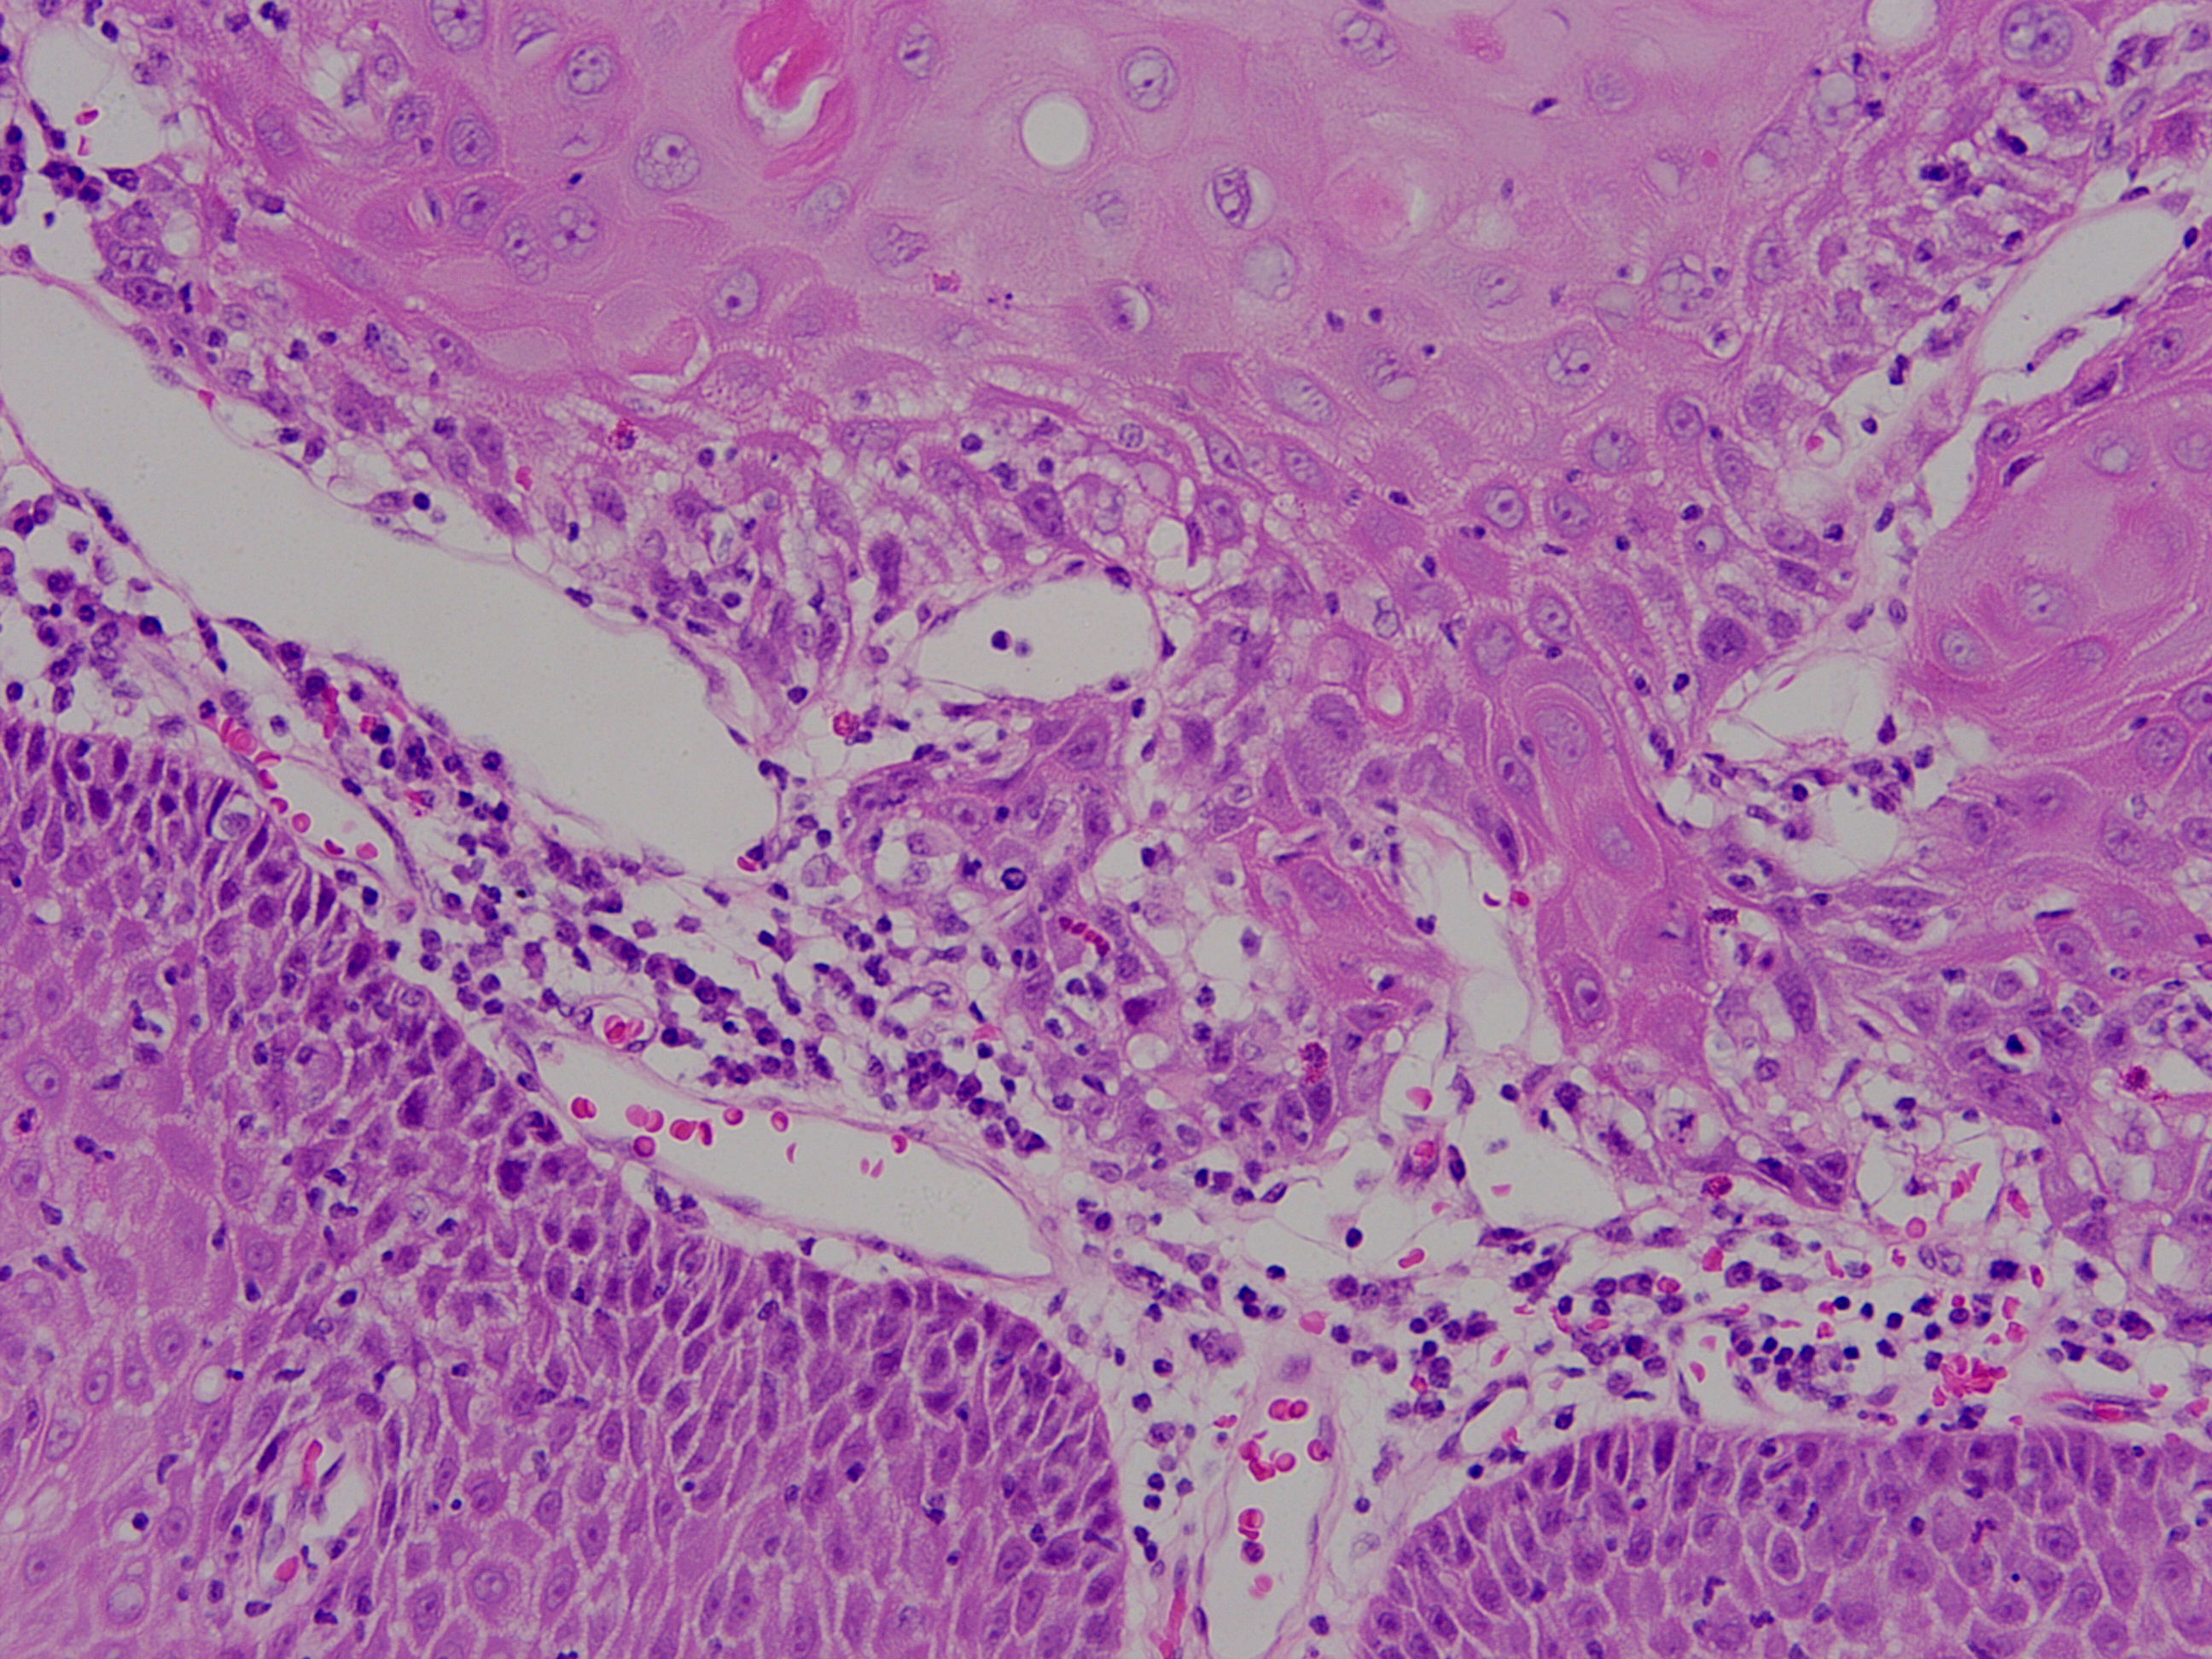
Figure 1. H&E, 20× objective.
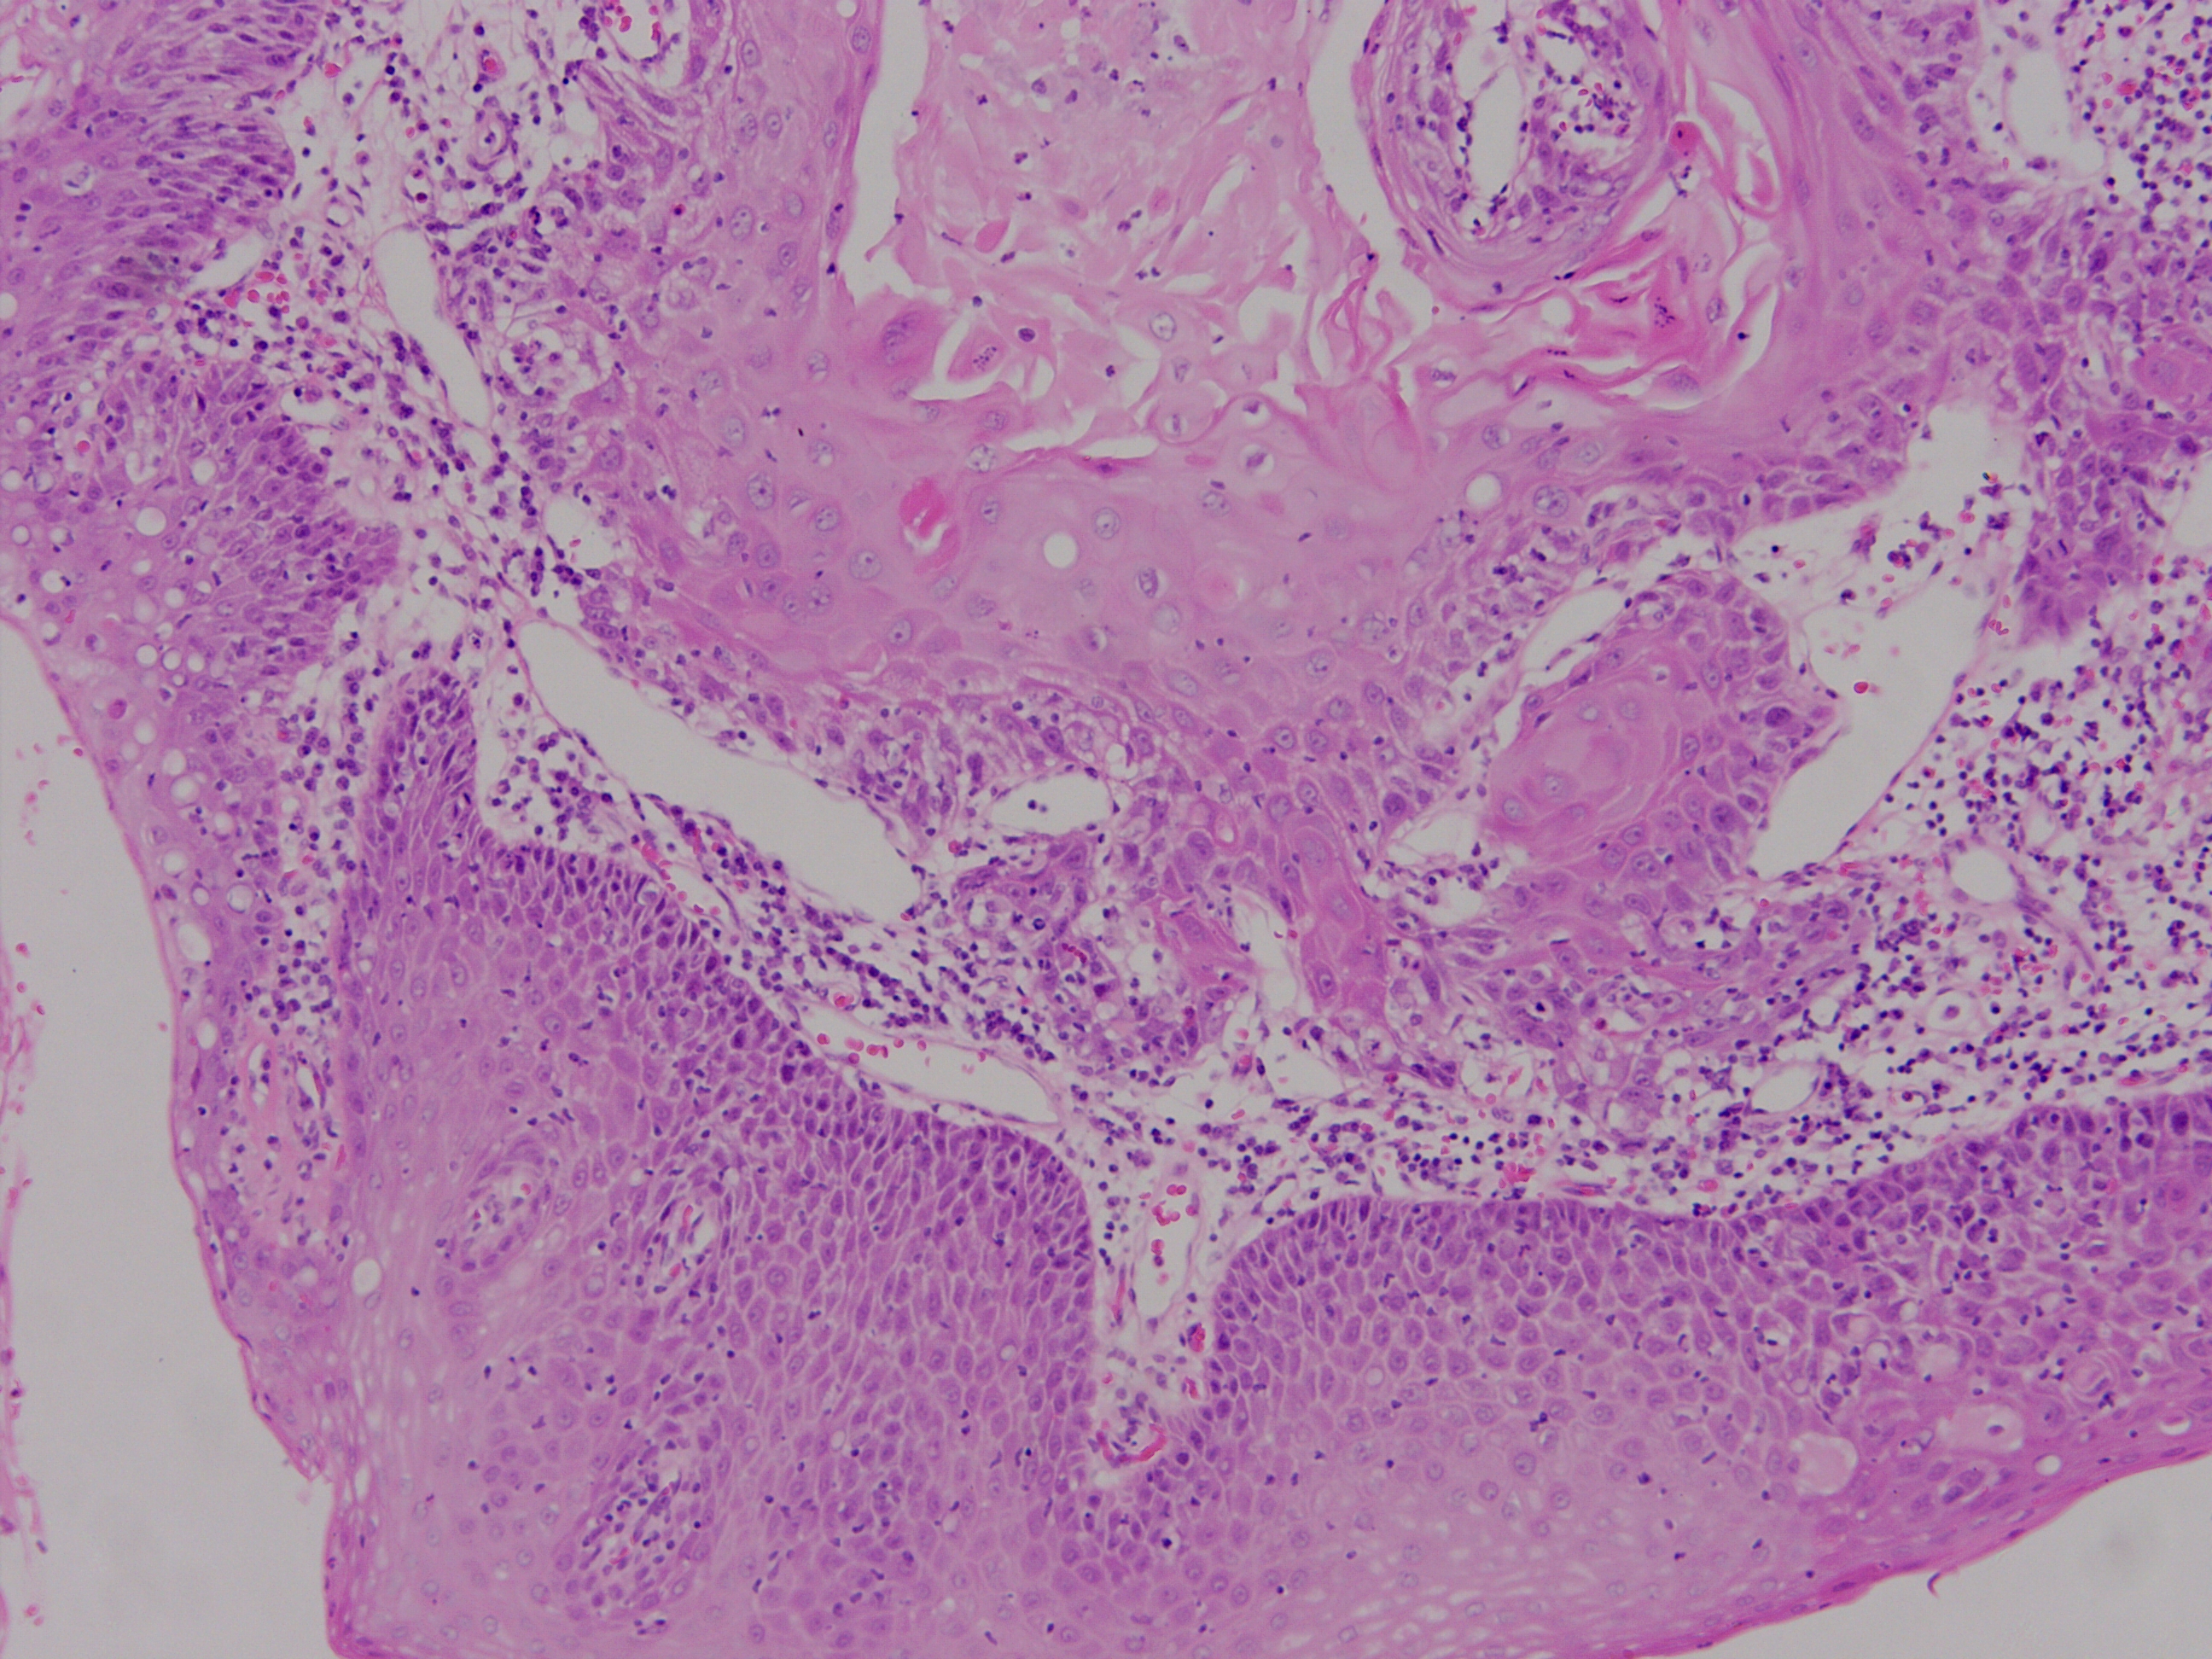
Figure 2. H&E, 10× objective.
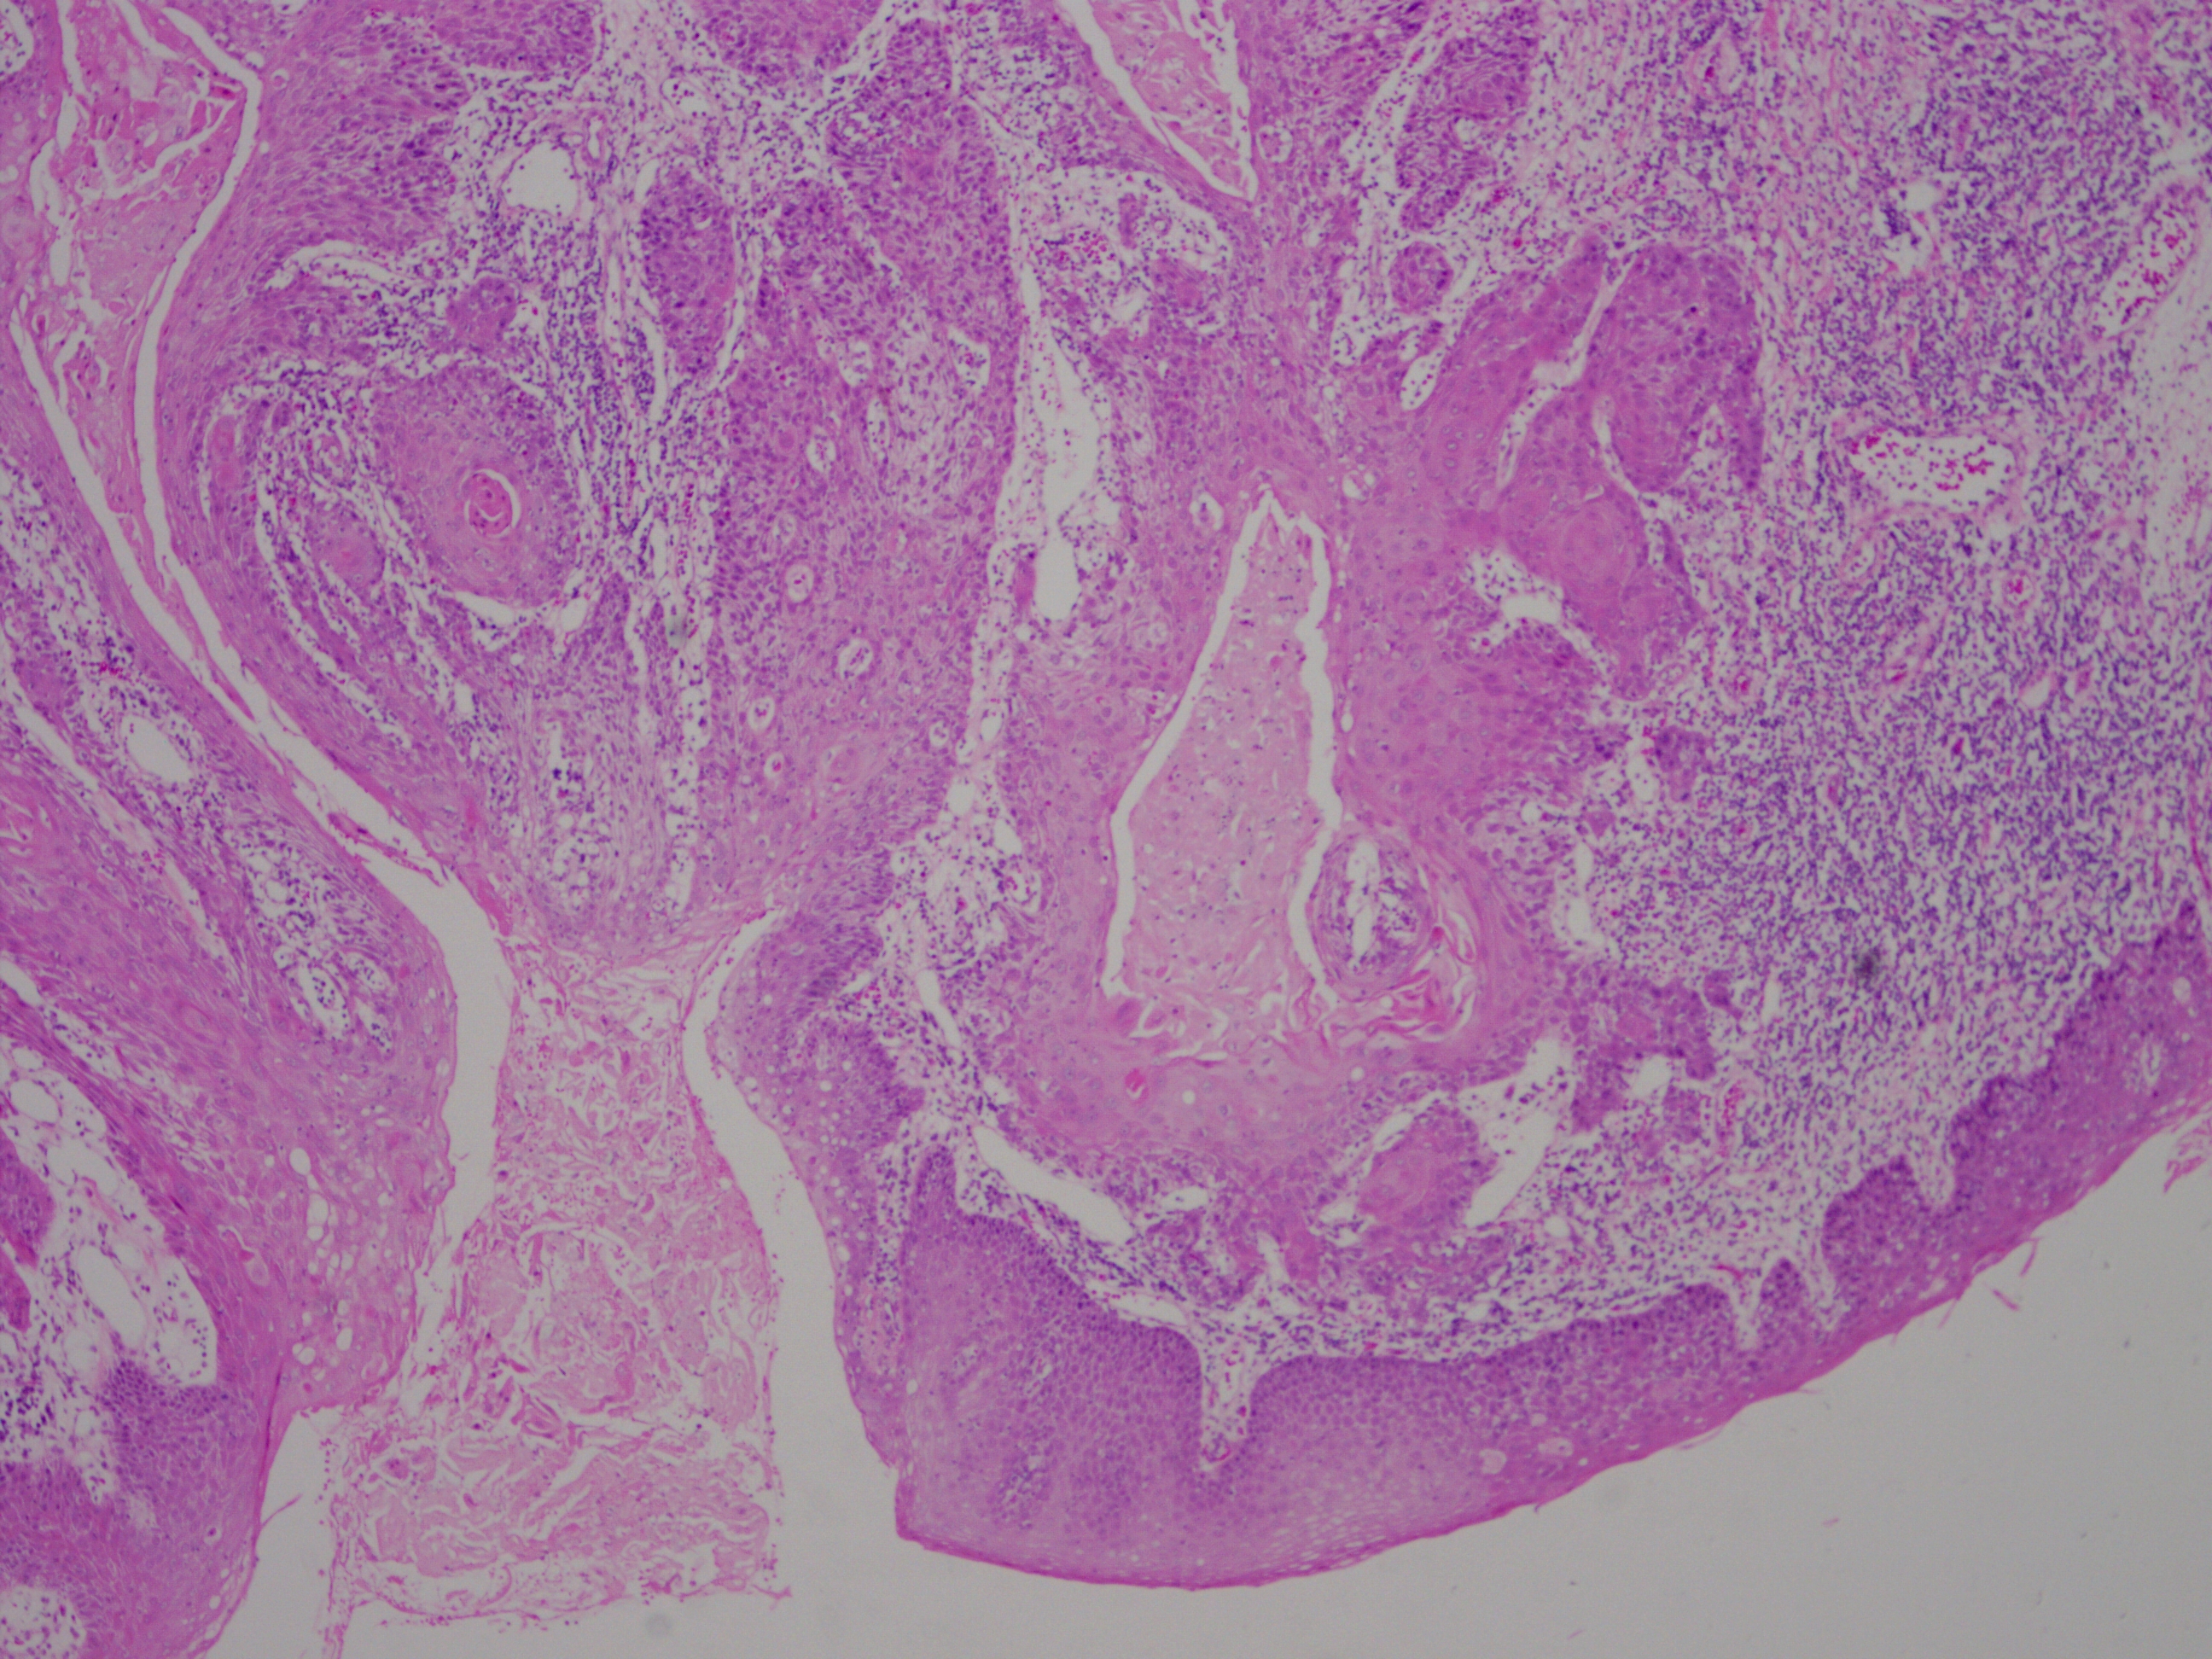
Figure 3. H&E, 4× objective.
Light microscopy, hematoxylin and eosin stain, tissue from the buccal mucosa. In view is the lesion.
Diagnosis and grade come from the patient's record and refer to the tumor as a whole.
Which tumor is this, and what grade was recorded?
Oral squamous cell carcinoma, well differentiated.